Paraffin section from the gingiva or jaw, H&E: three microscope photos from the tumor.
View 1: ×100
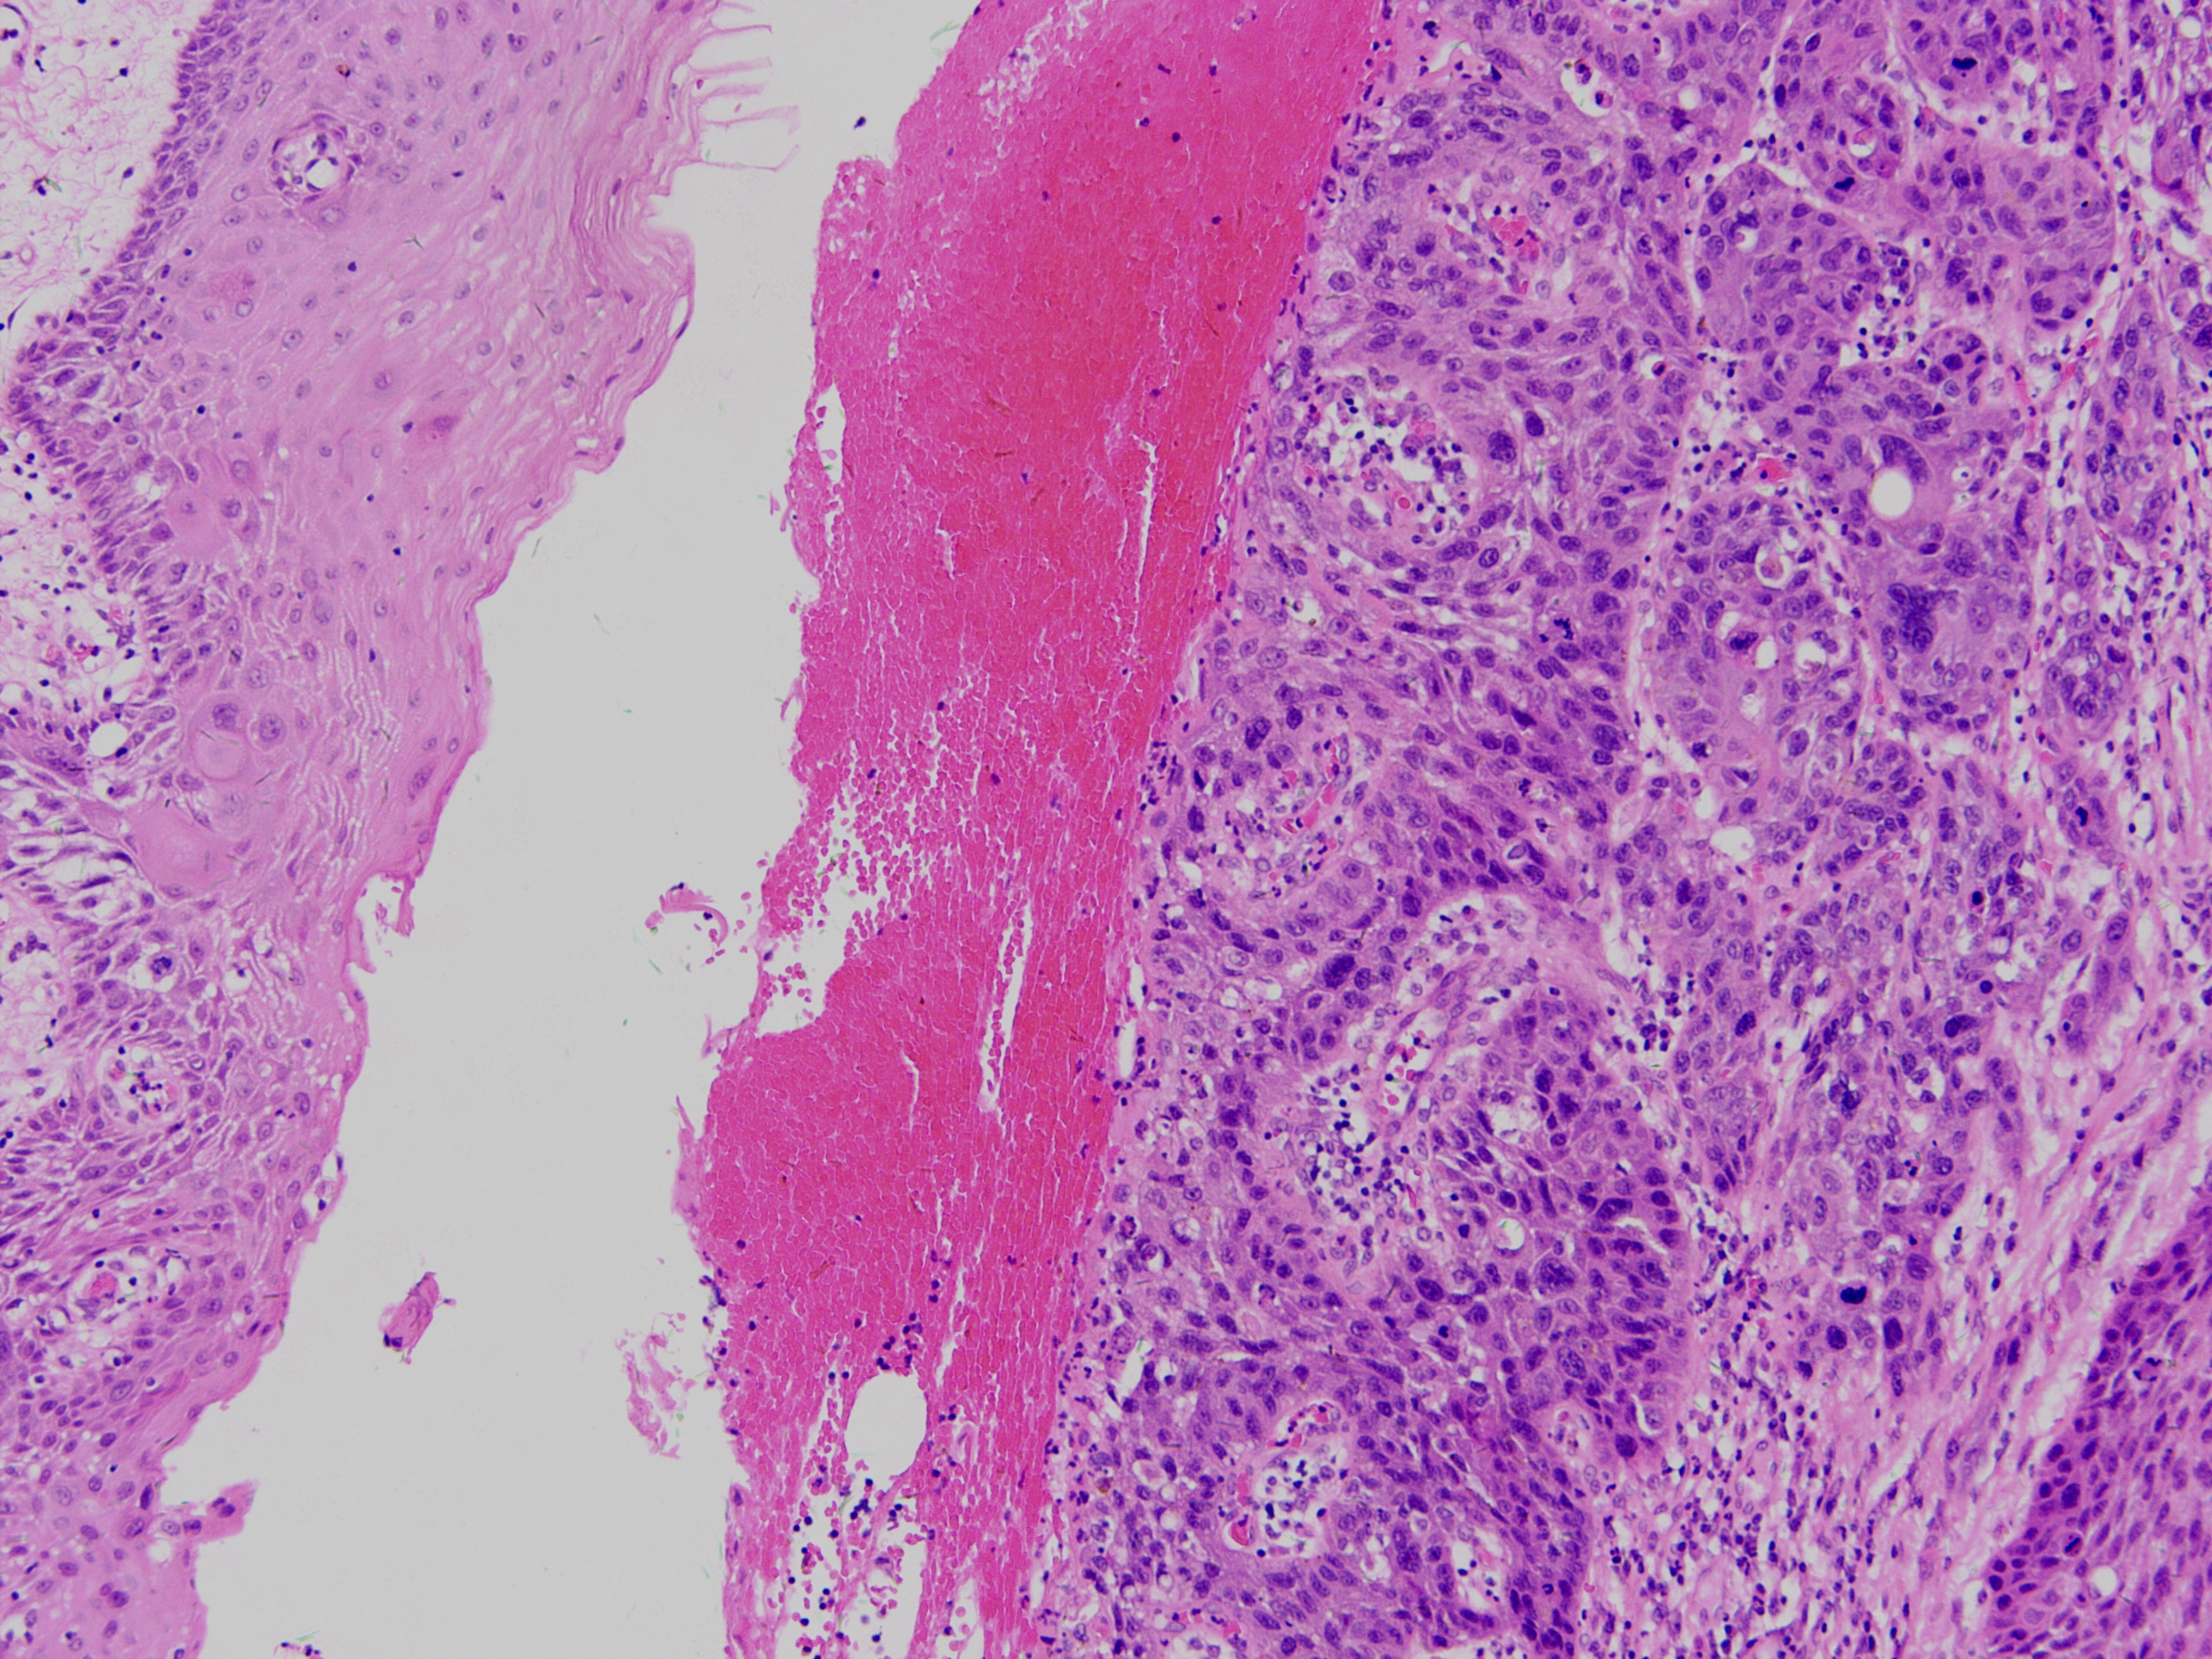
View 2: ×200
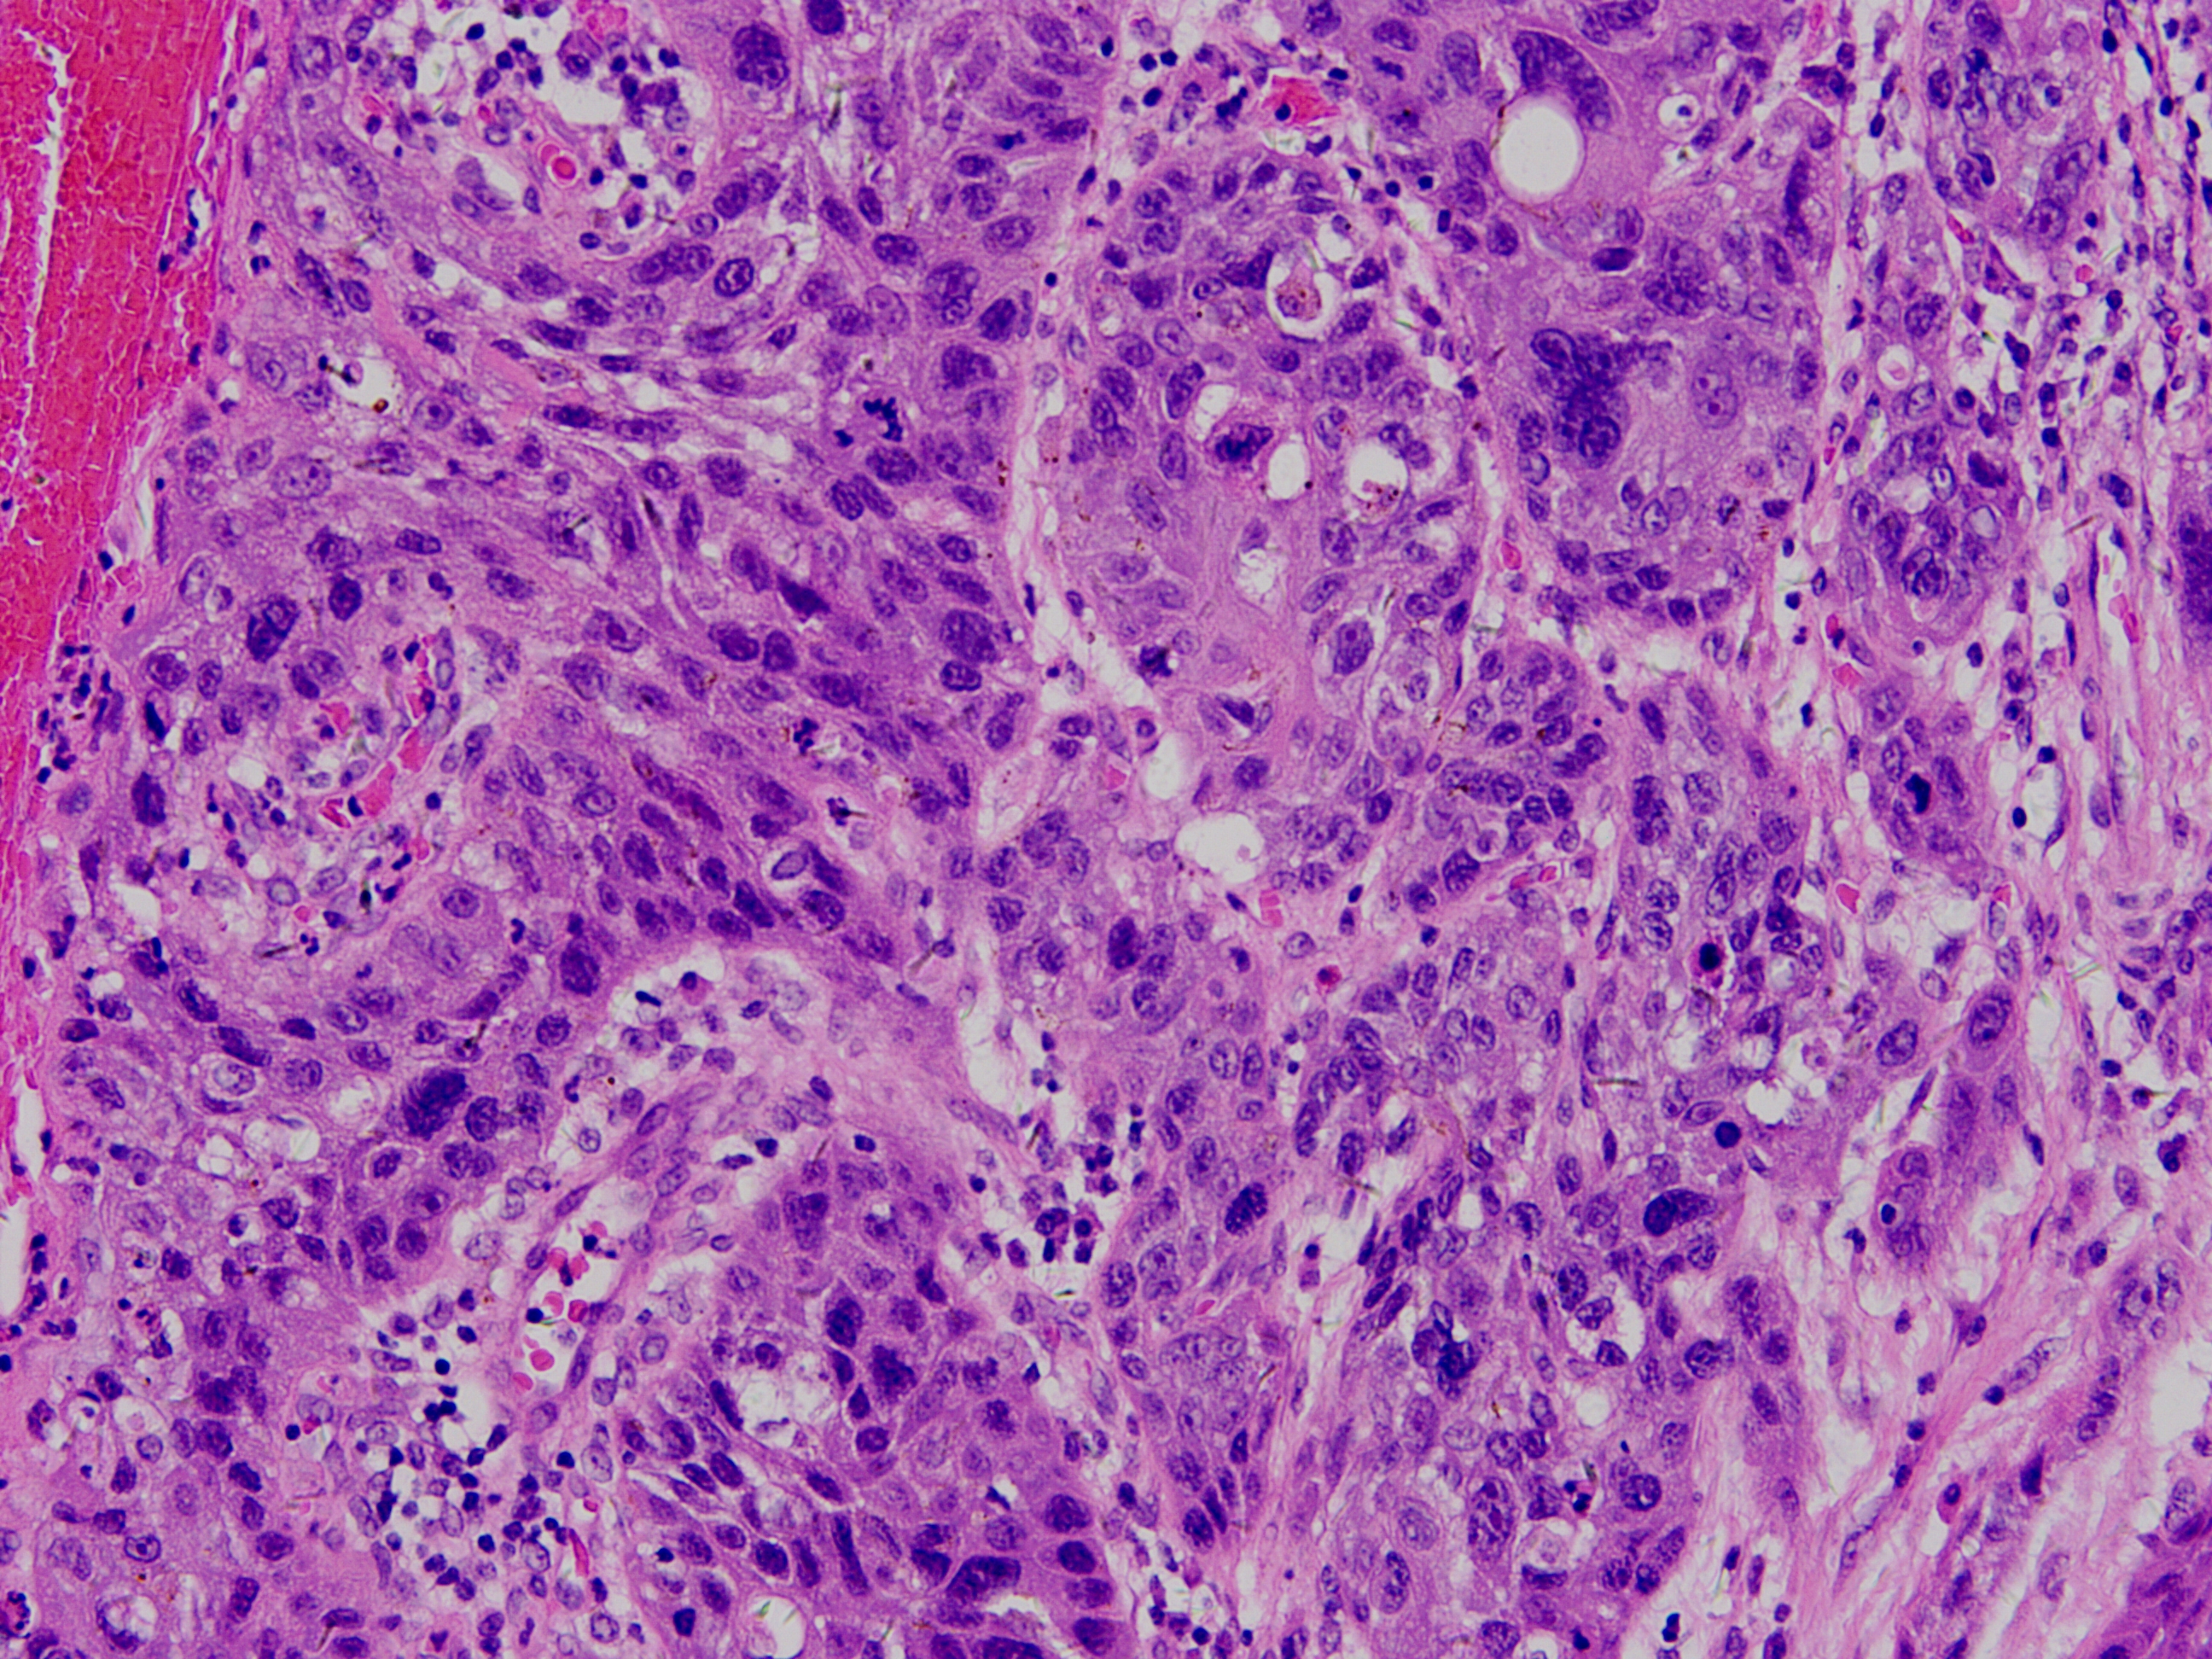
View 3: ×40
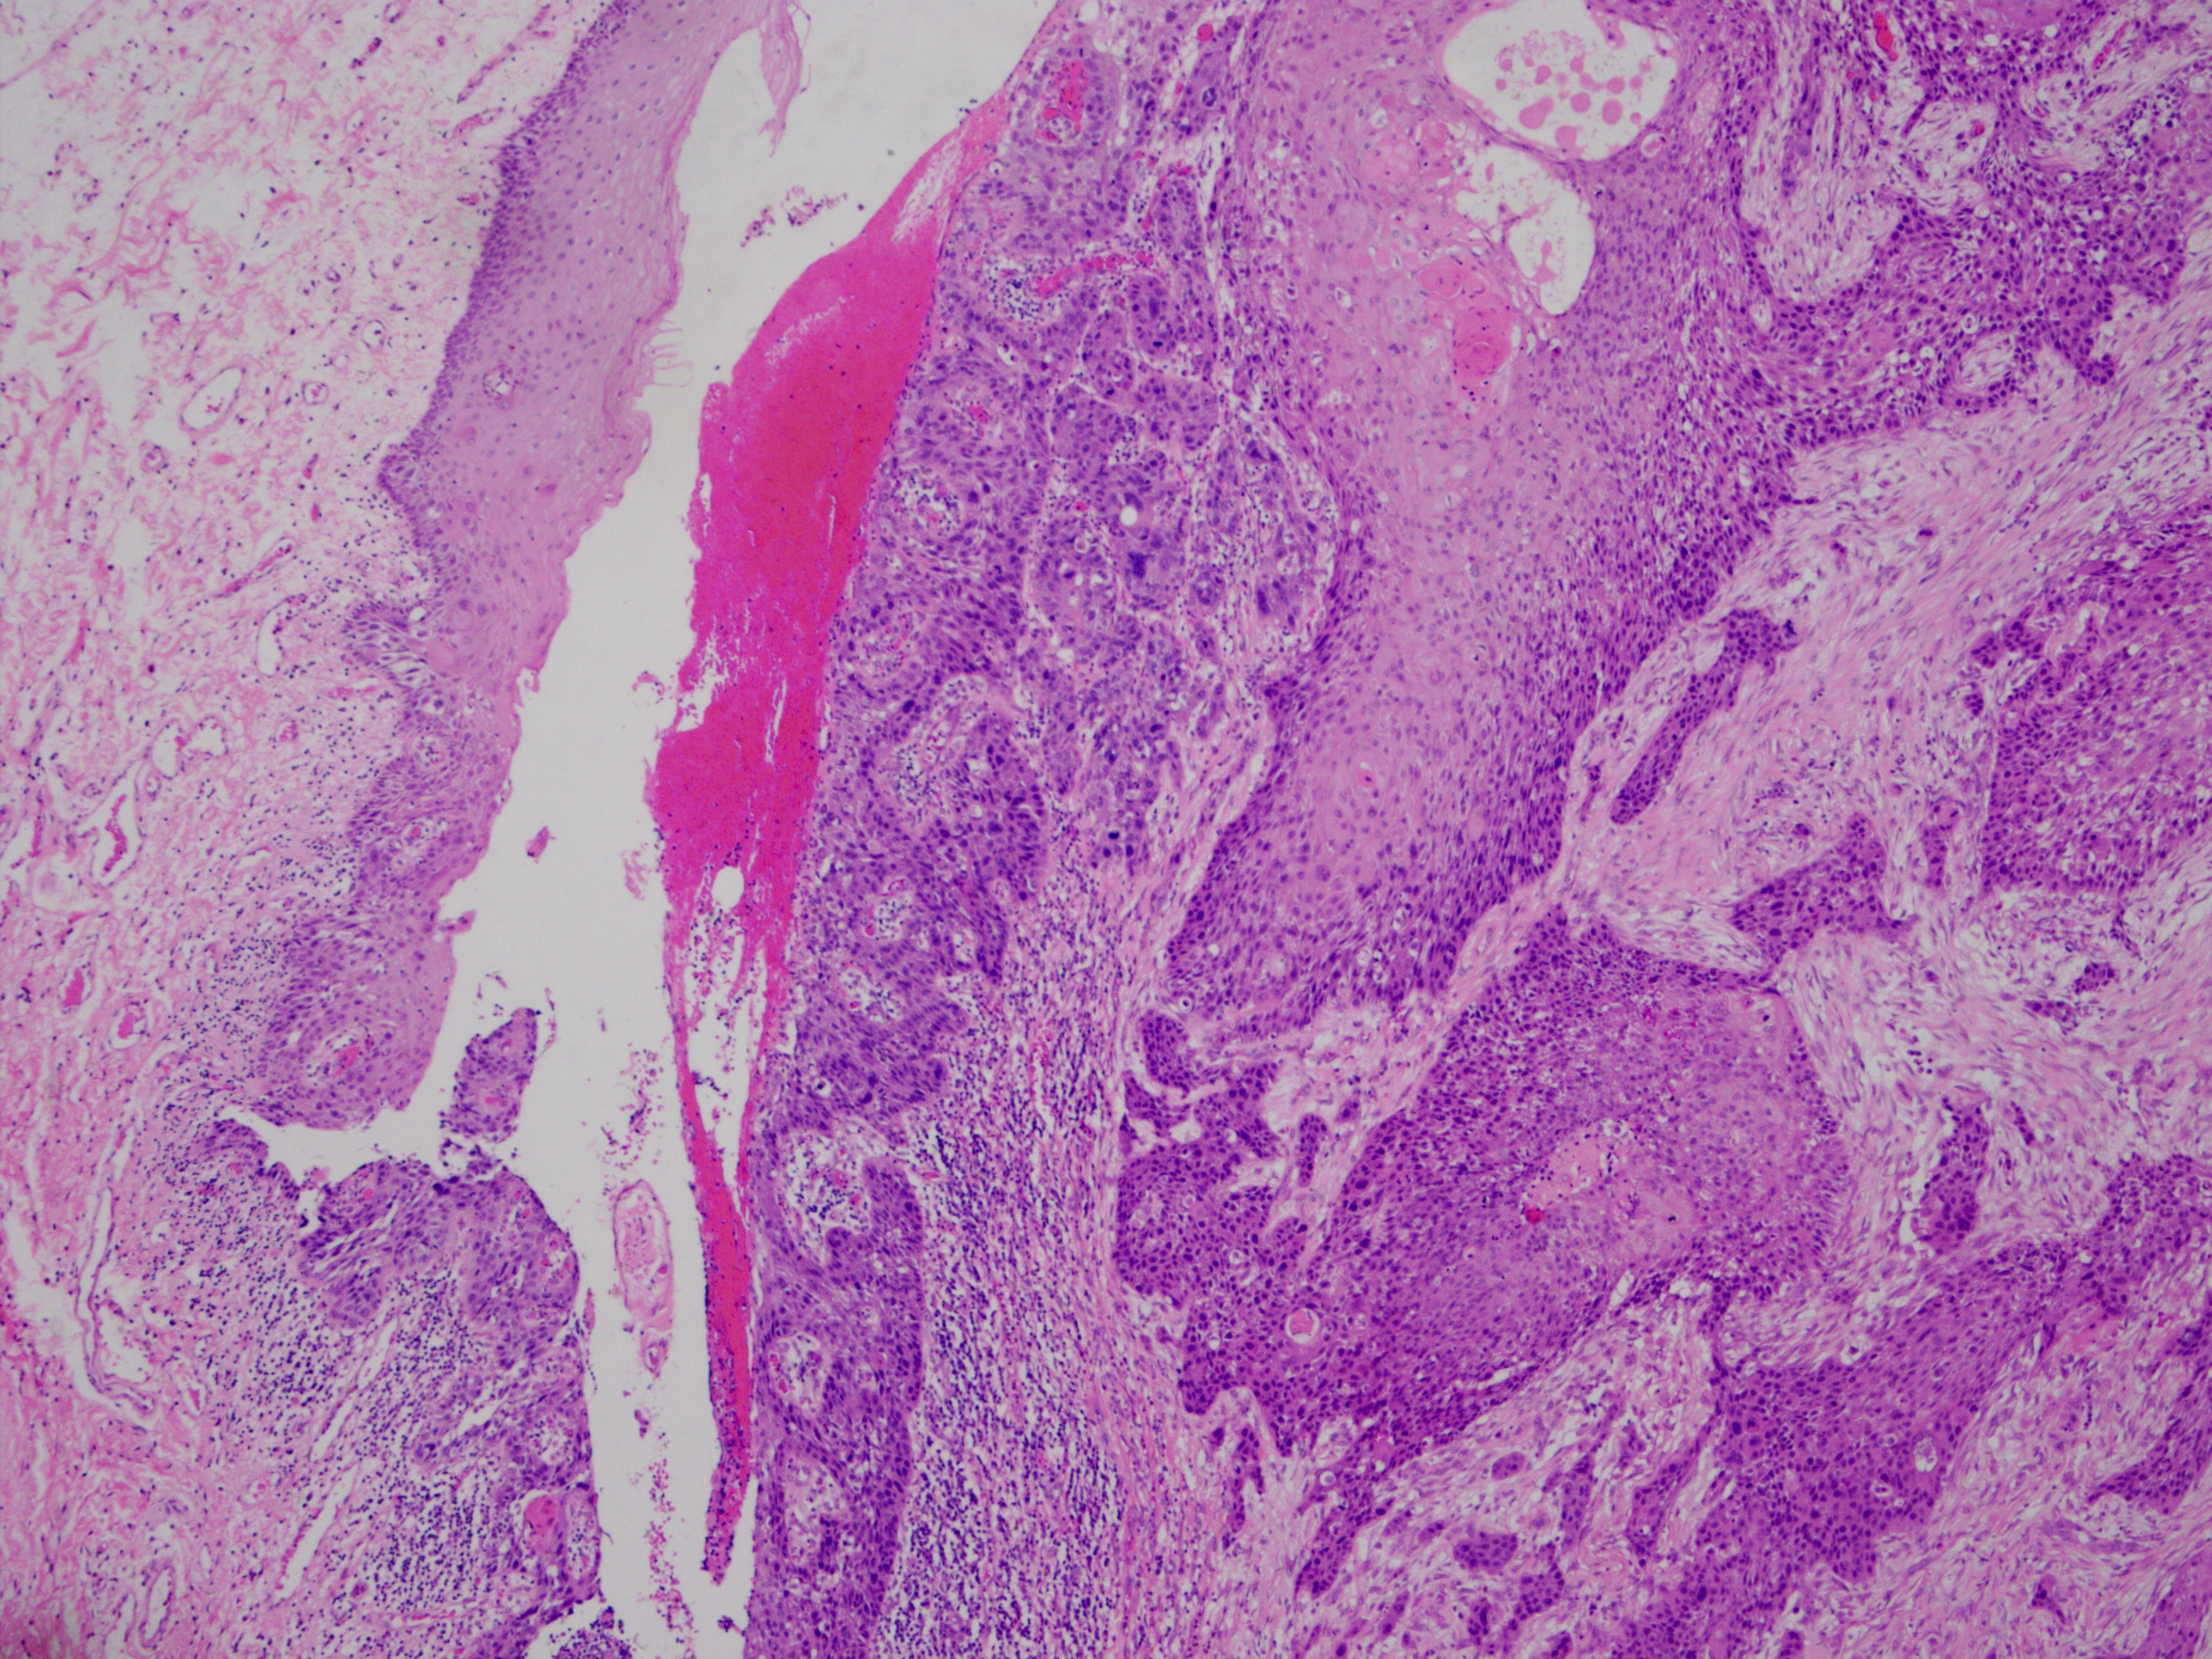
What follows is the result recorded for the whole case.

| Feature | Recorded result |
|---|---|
| Diagnosis | squamous cell carcinoma |
| Differentiation | moderately differentiated |